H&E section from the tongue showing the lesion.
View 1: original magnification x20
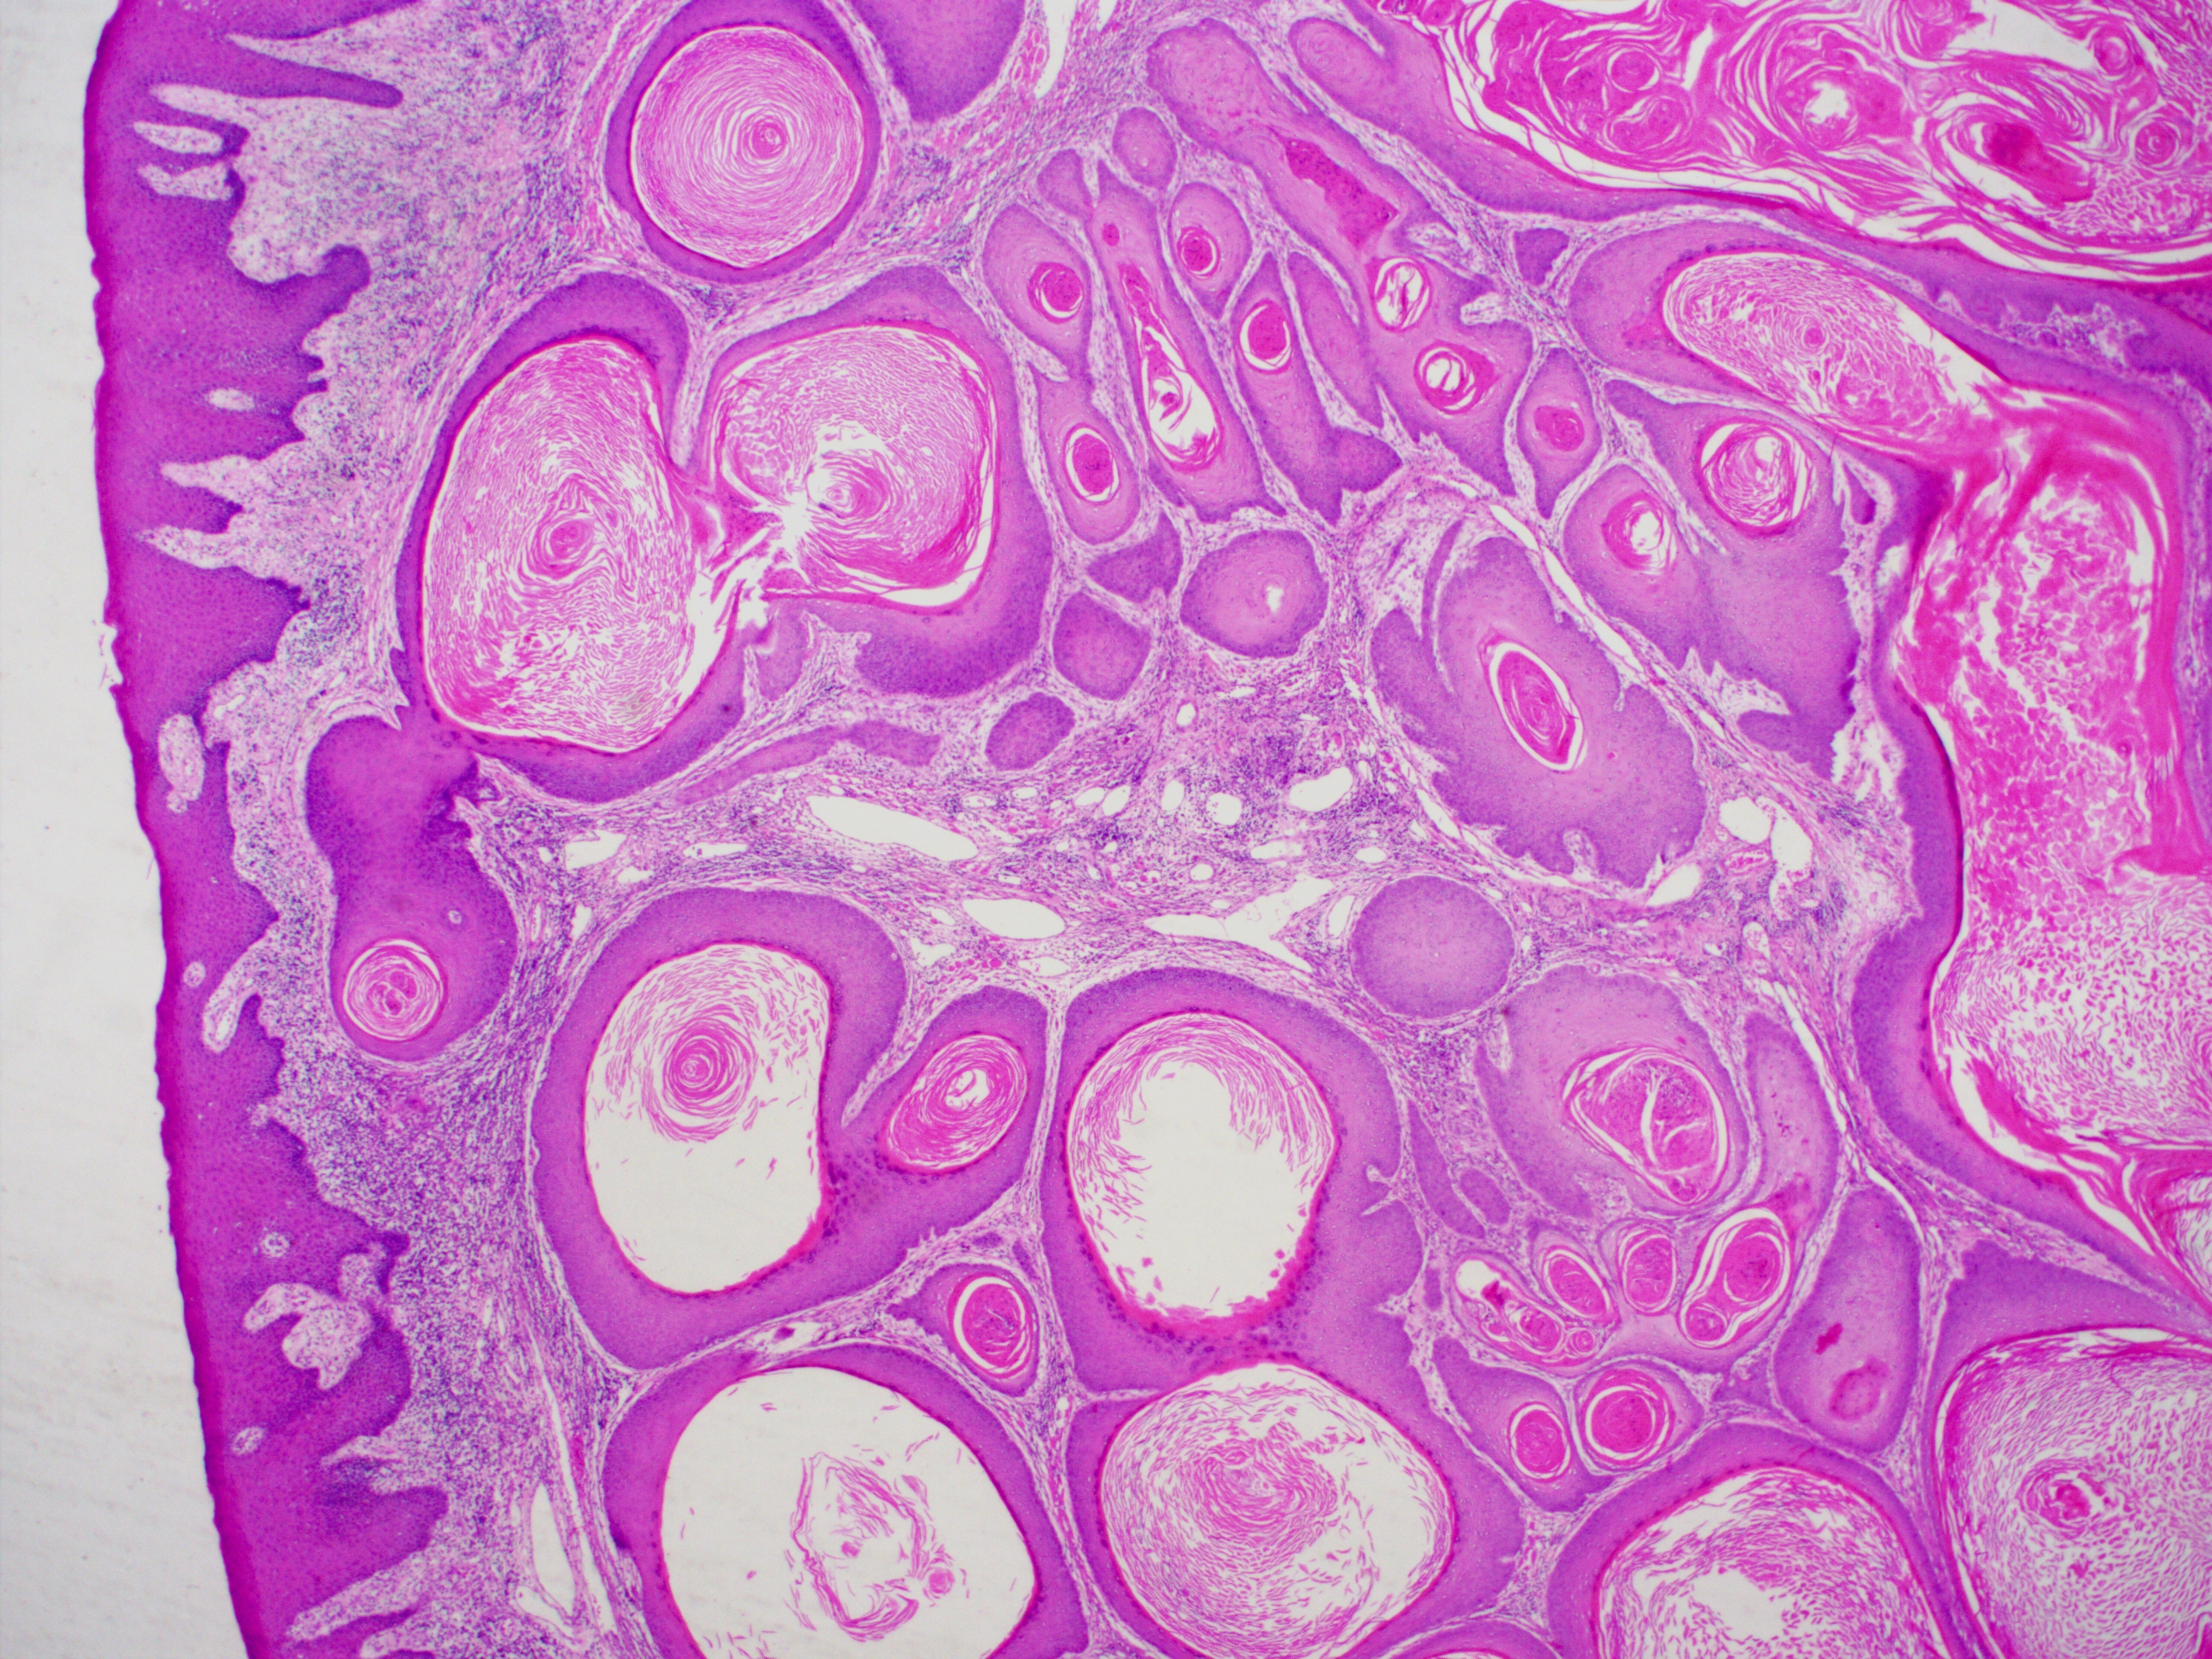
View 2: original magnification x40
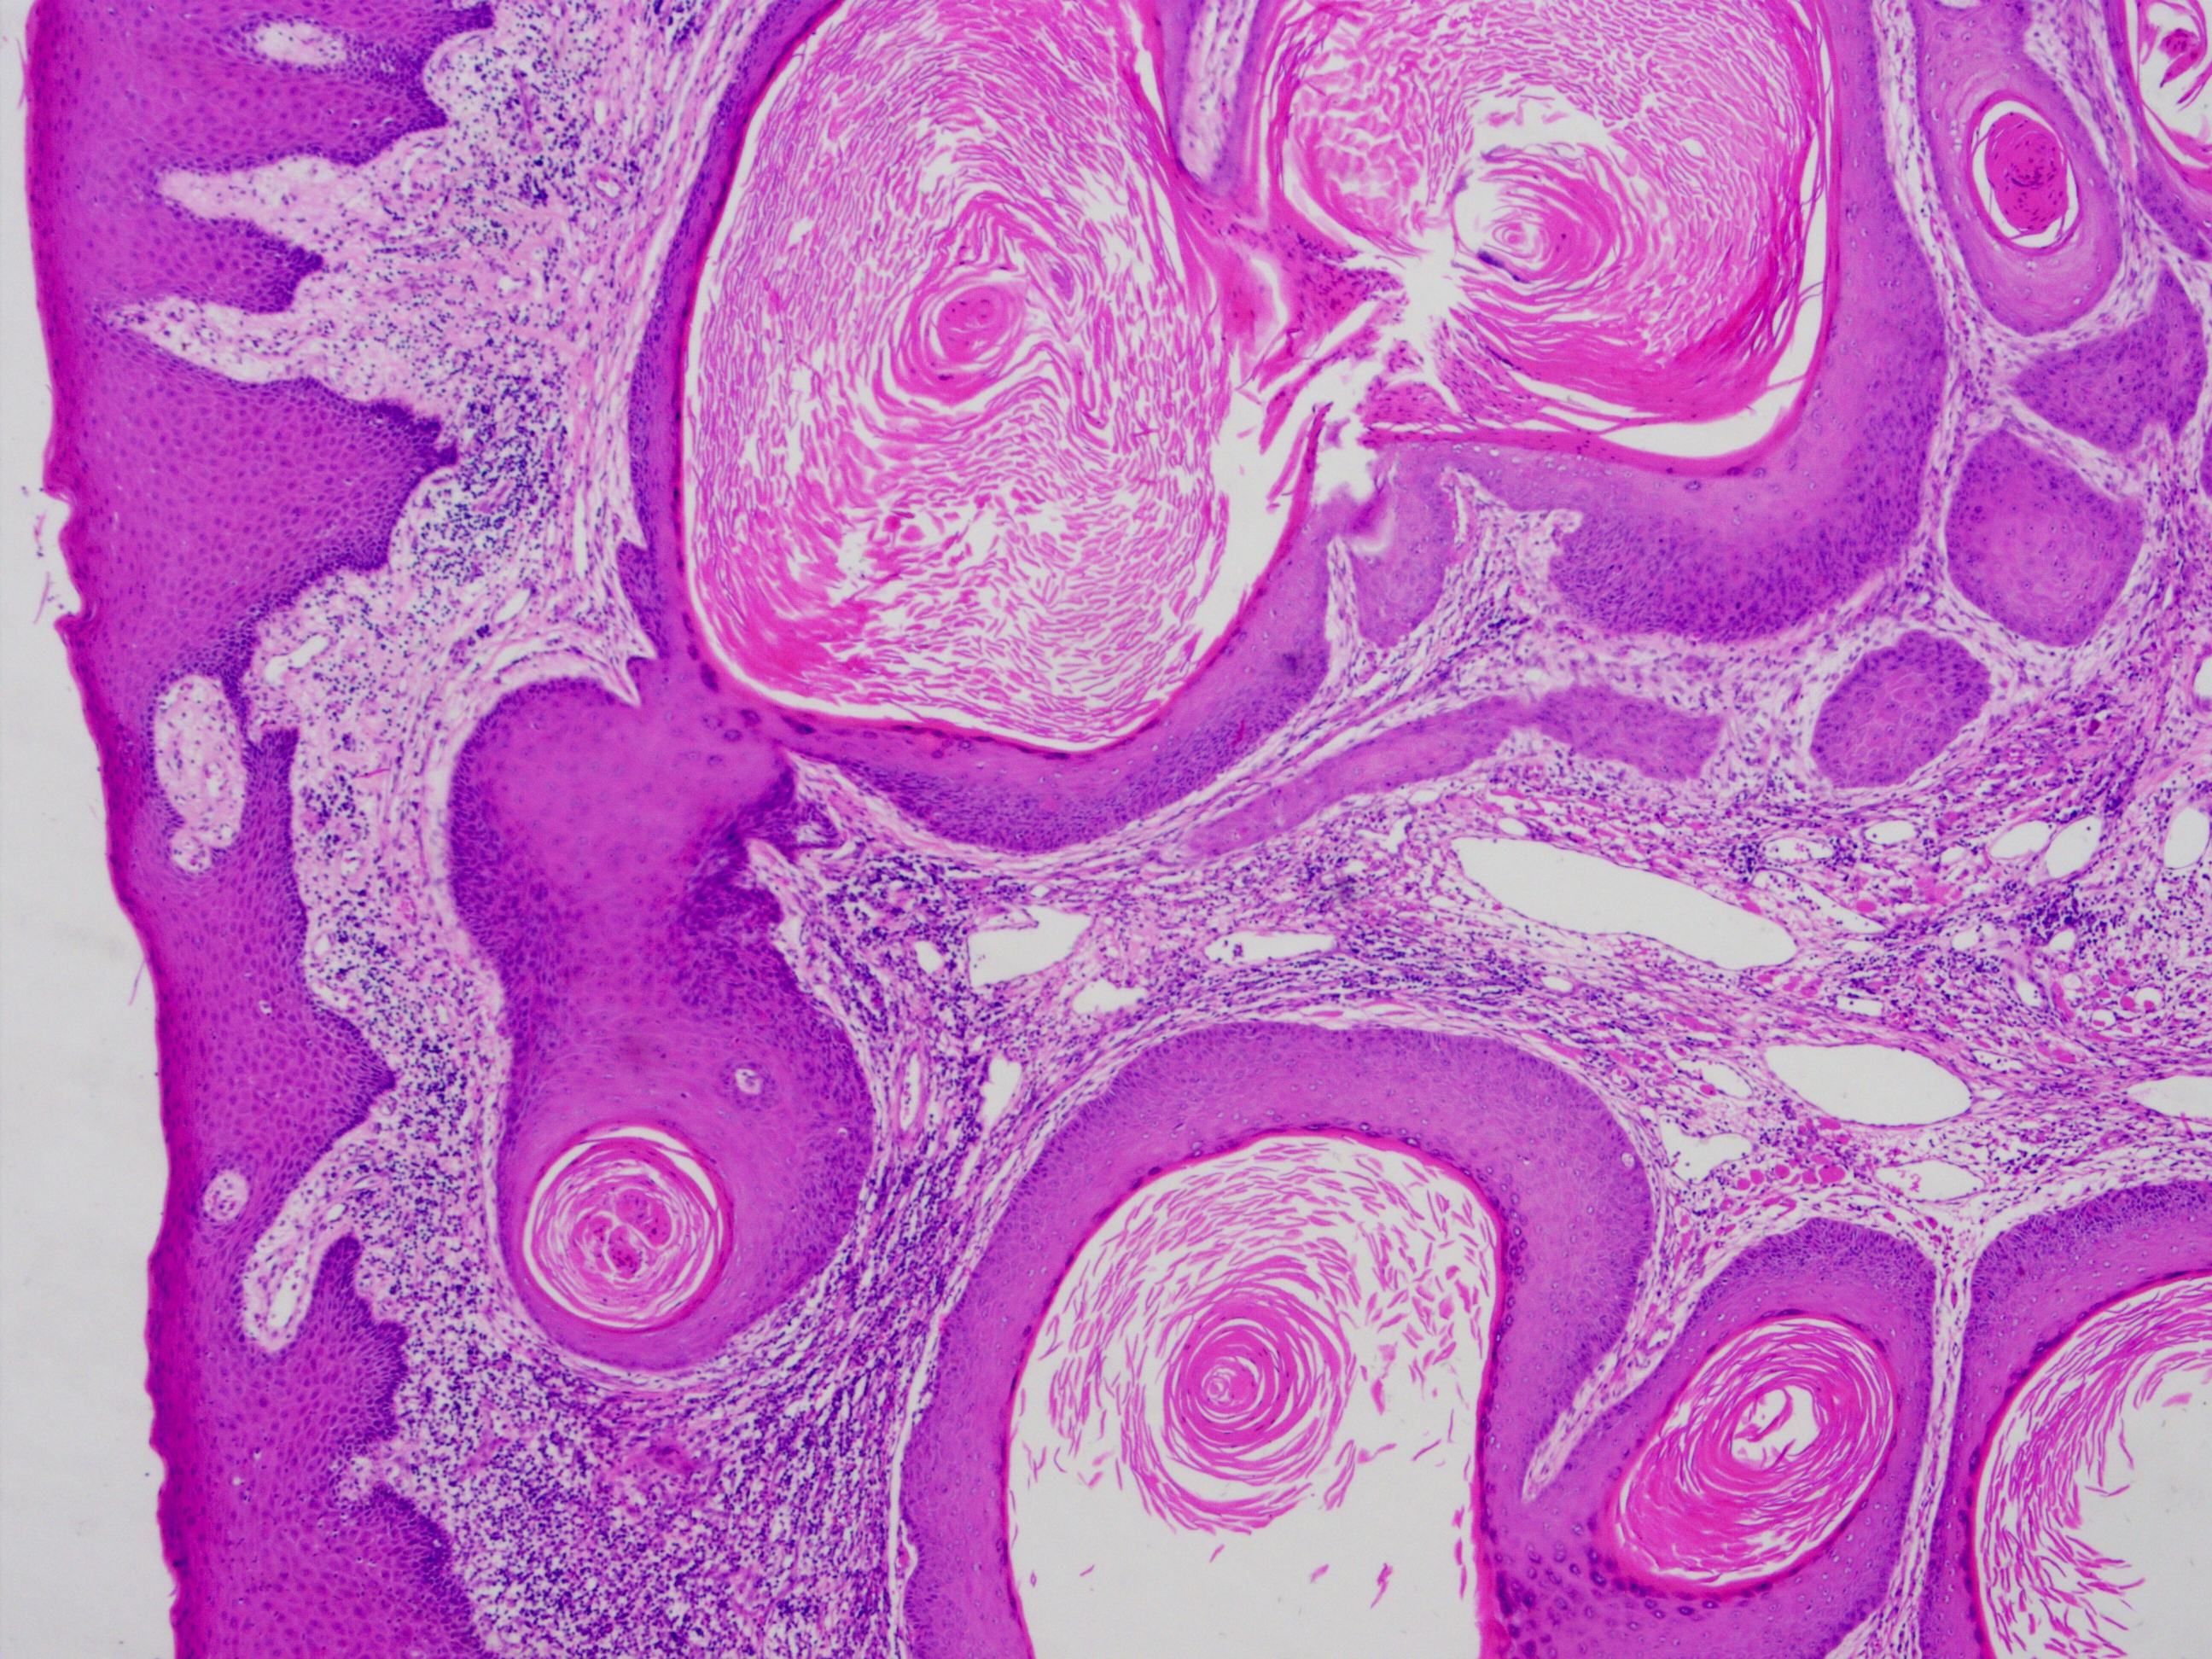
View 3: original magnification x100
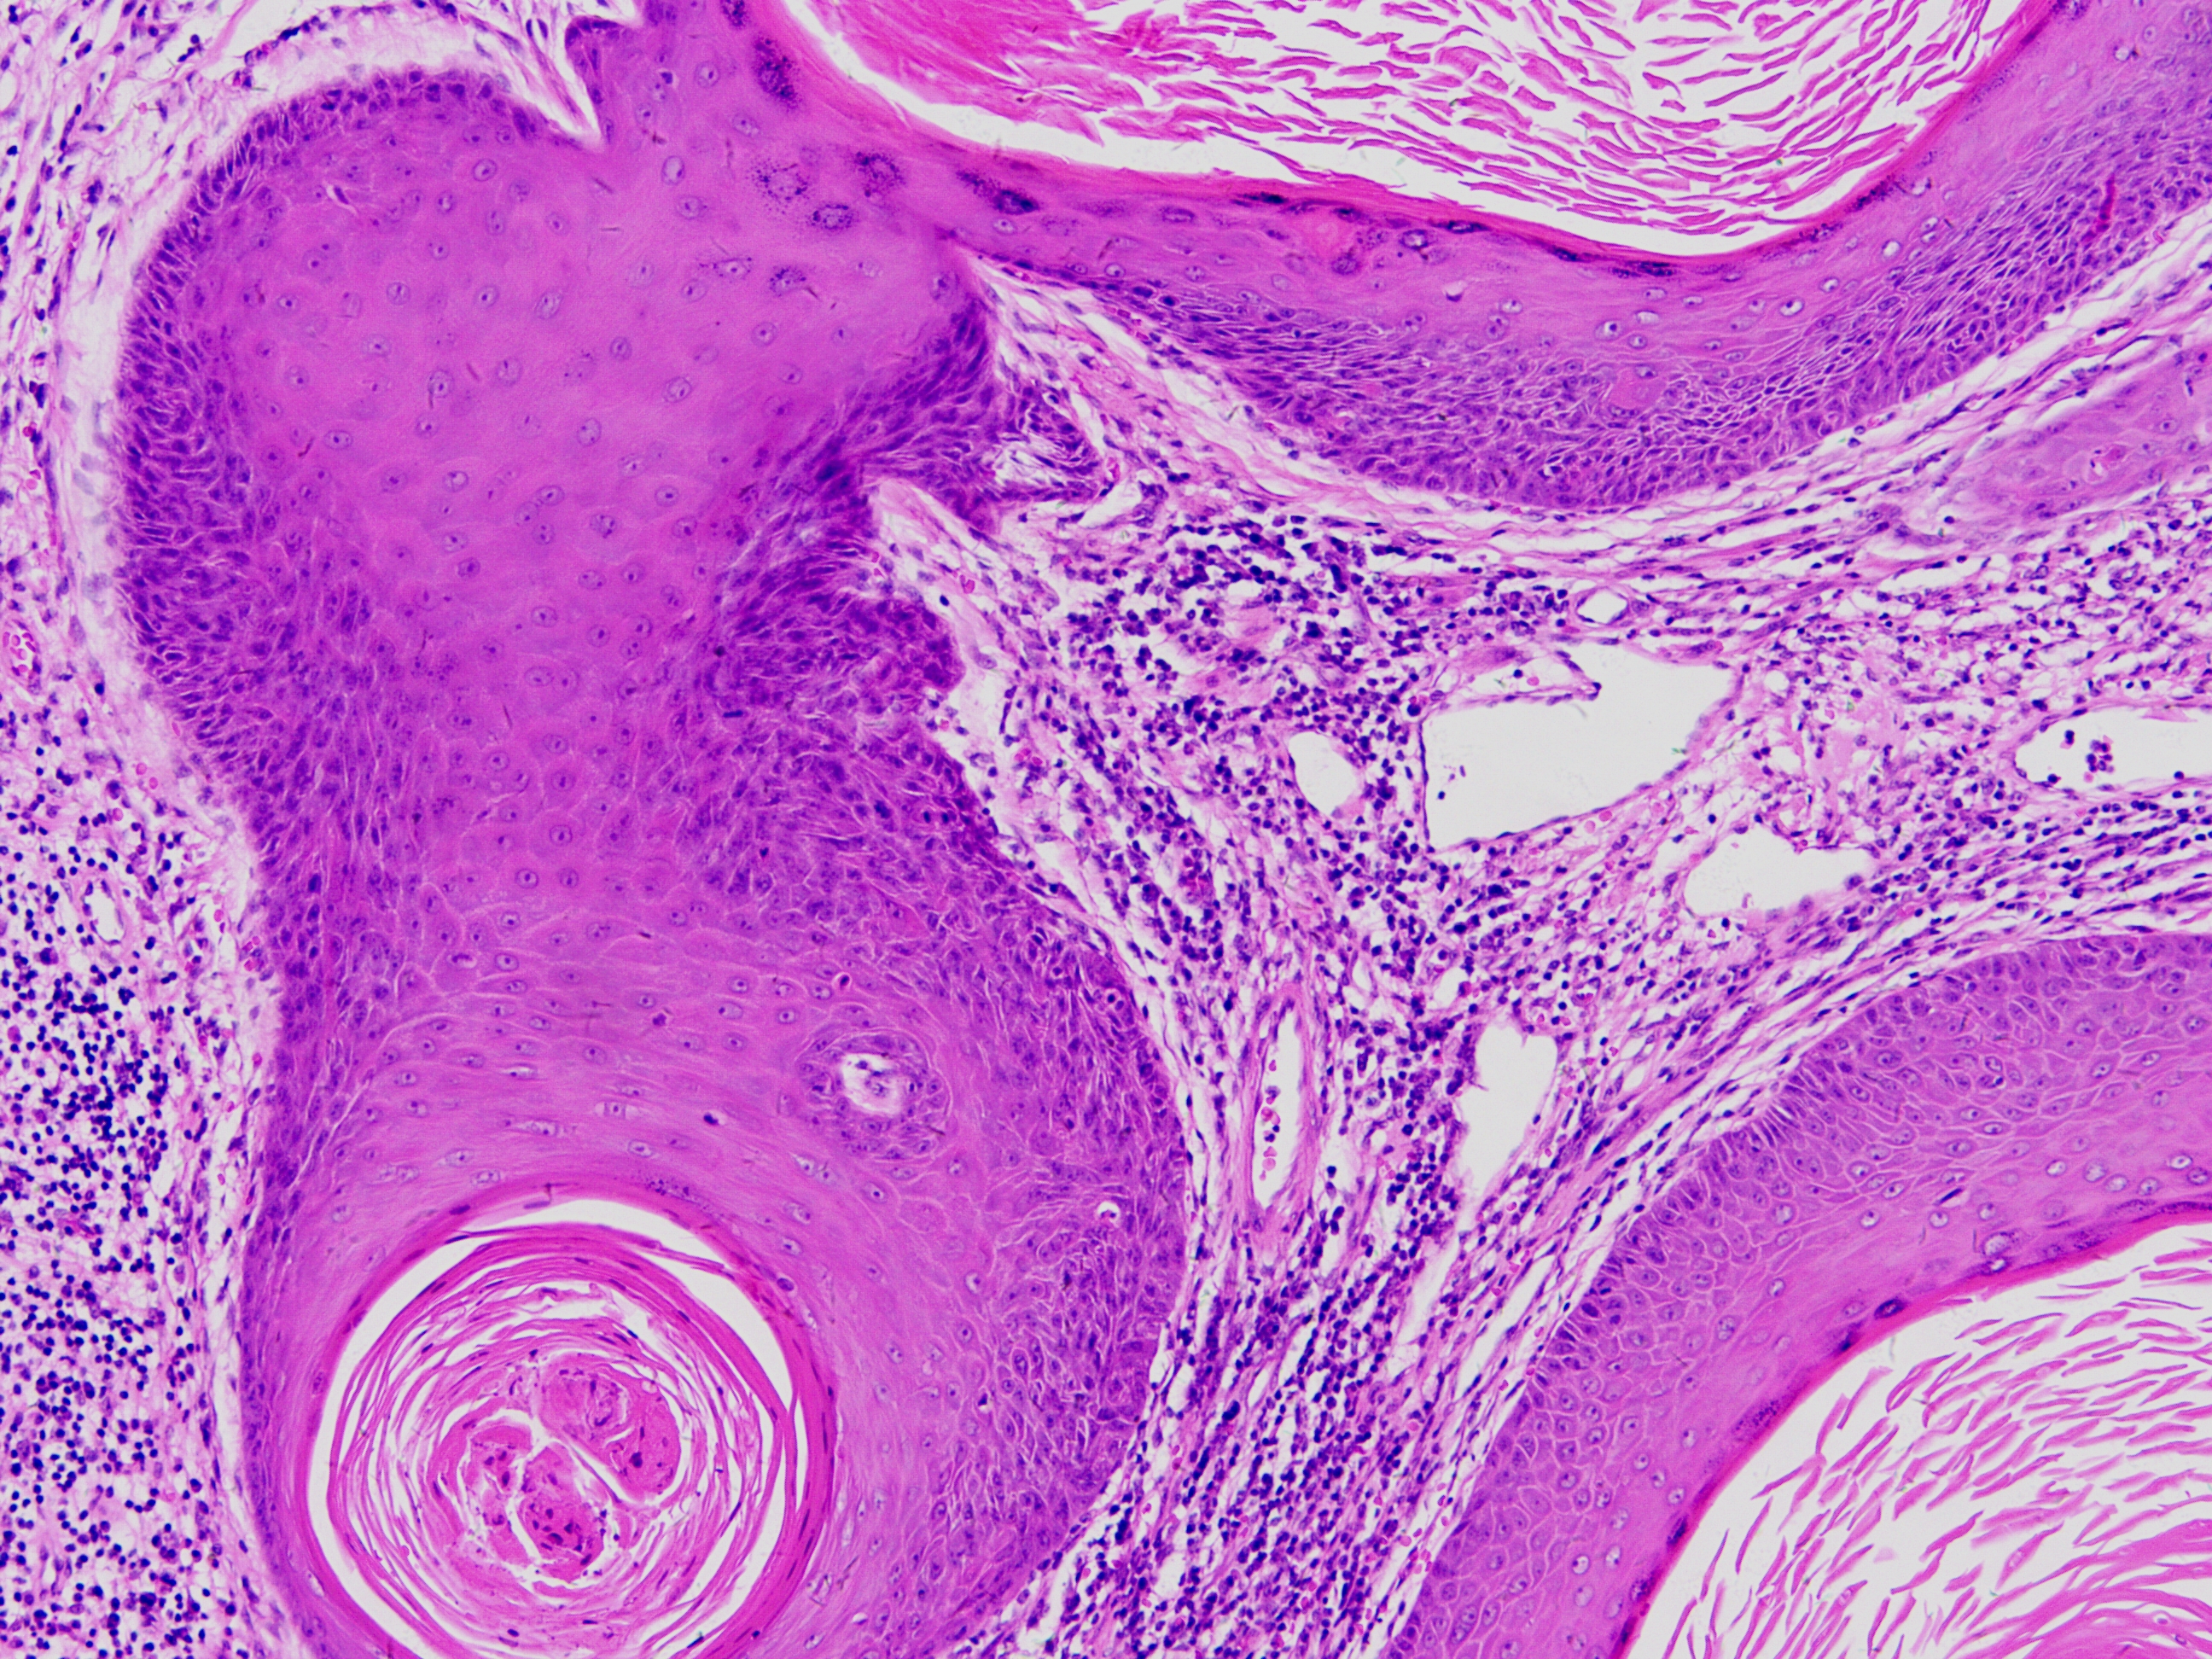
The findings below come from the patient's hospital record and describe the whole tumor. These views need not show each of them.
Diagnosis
Squamous cell carcinoma (SCC), well differentiated.
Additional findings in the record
No evidence of intravascular tumor emboli, perineural invasion or regional lymph node metastasis is recorded. The record gives the resection margin as clear of tumor.